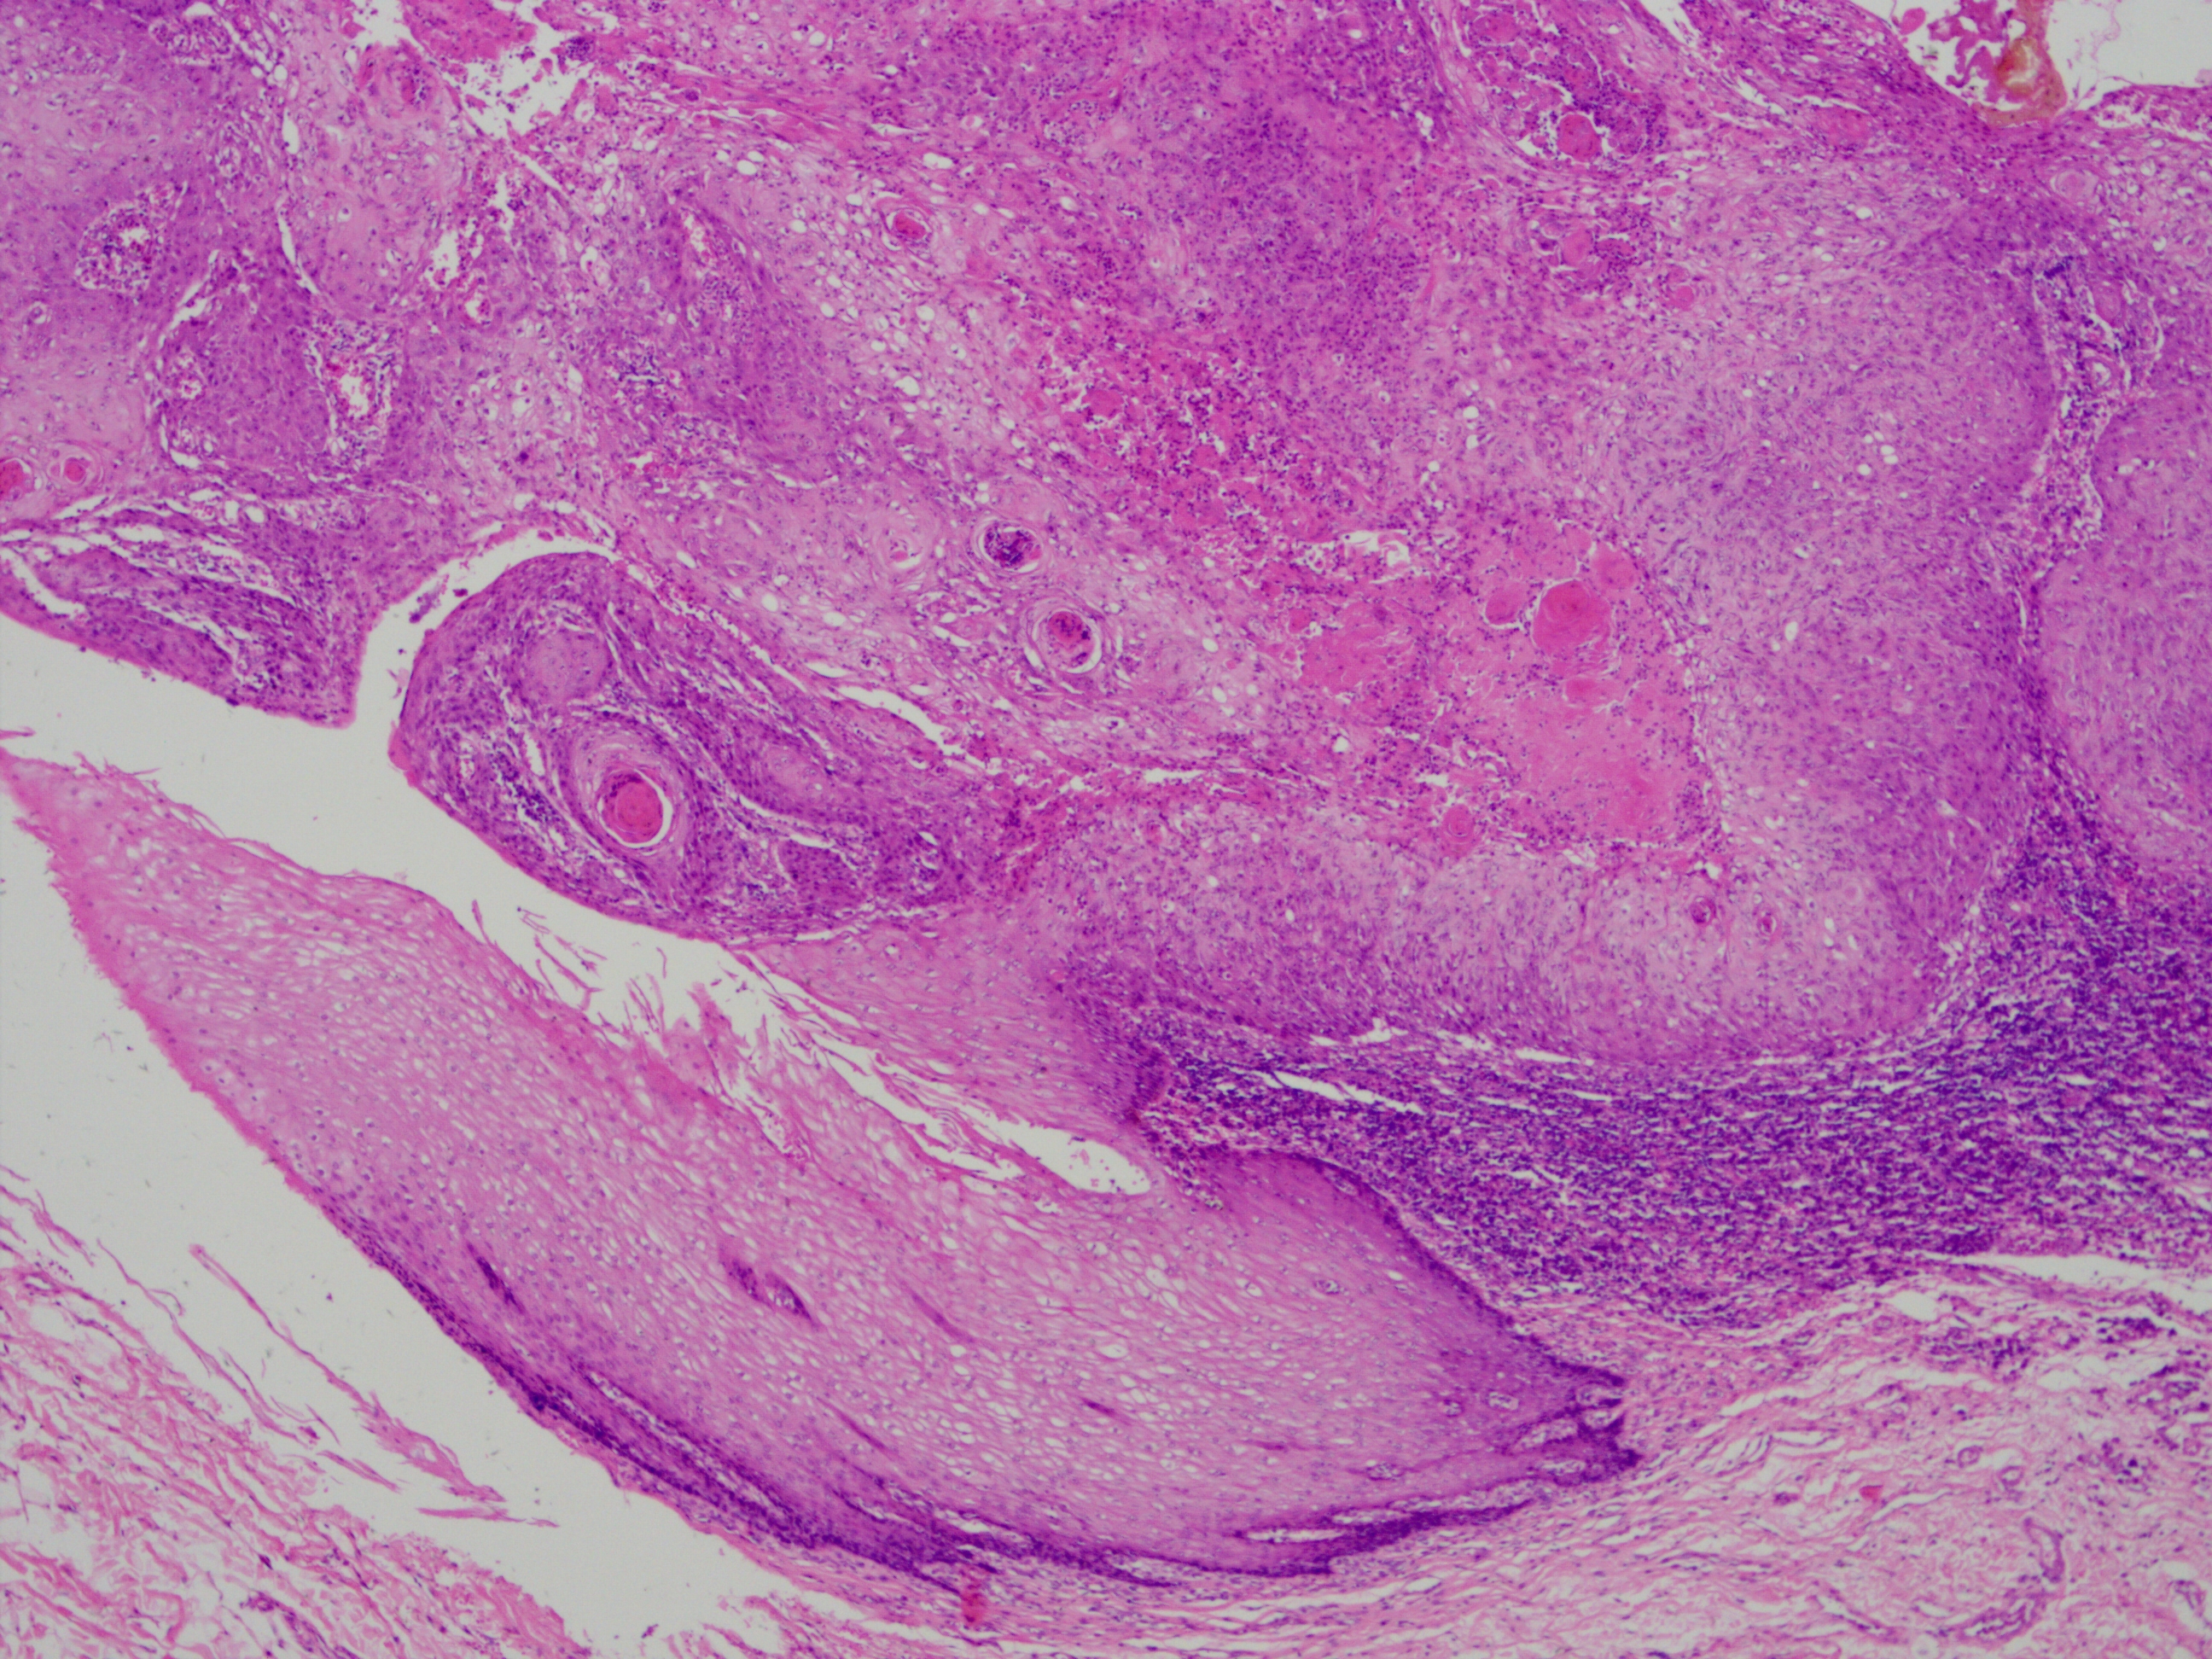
Above: 4× objective.
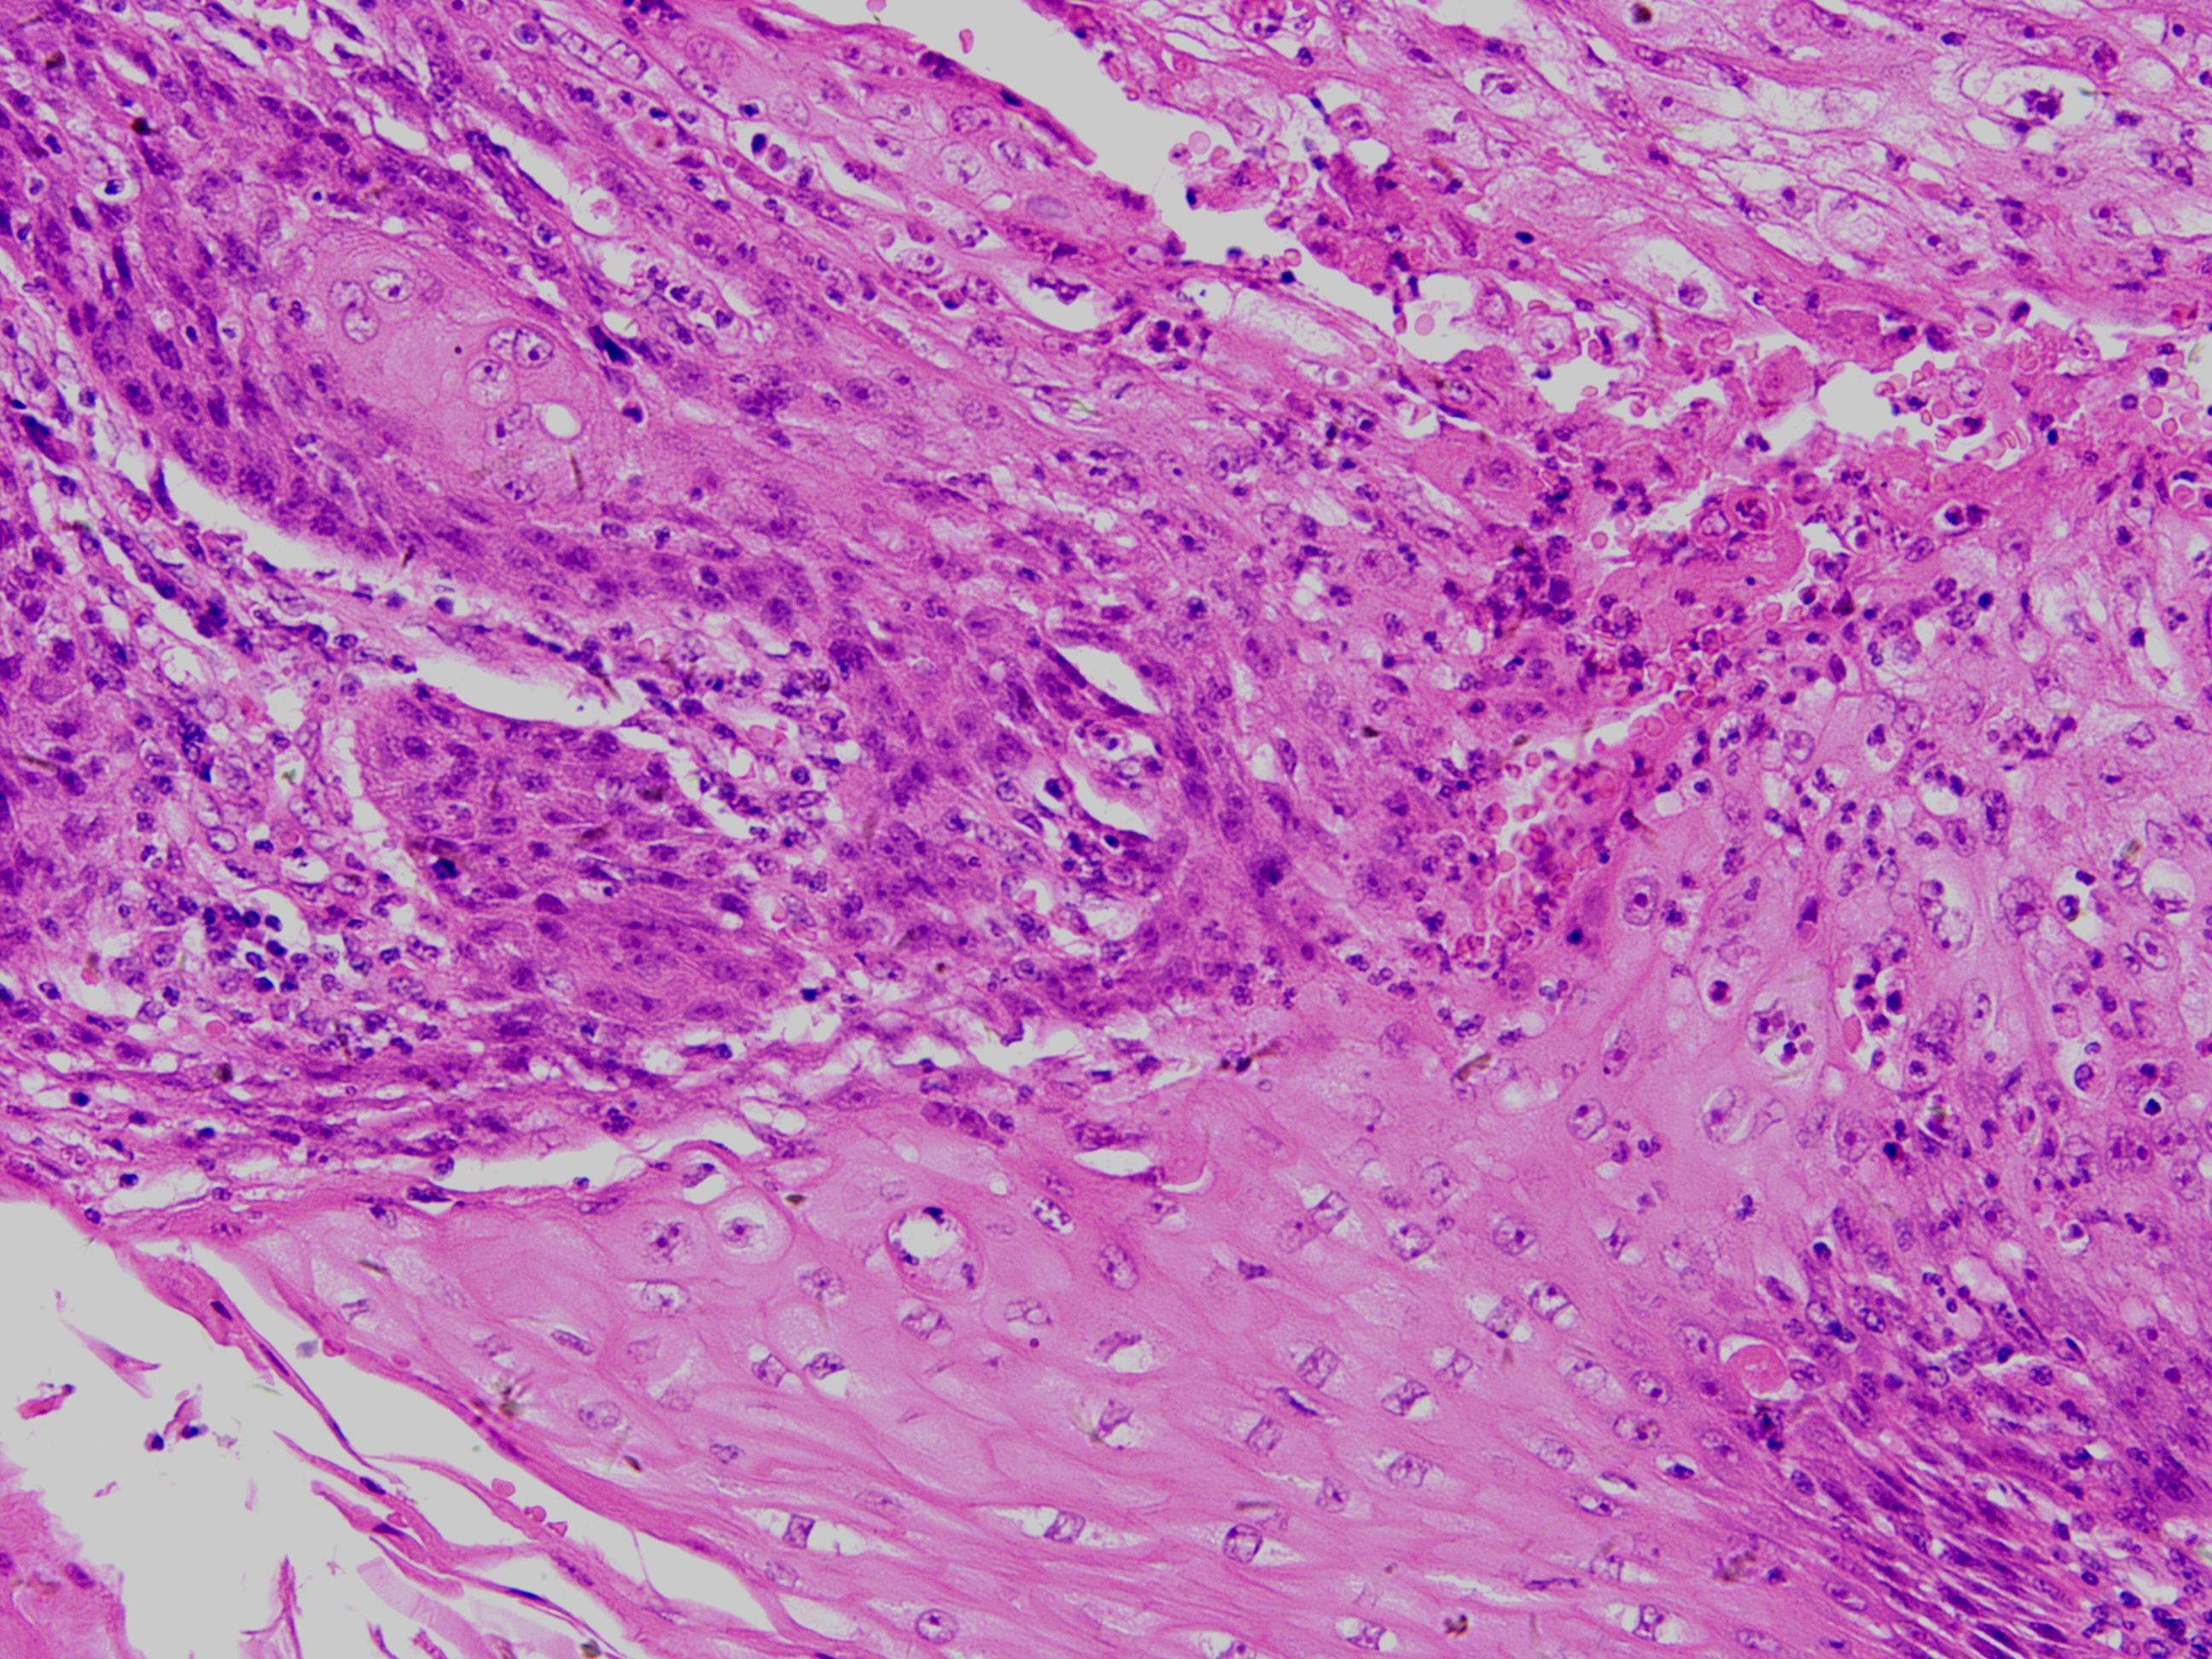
Above: 20× objective.
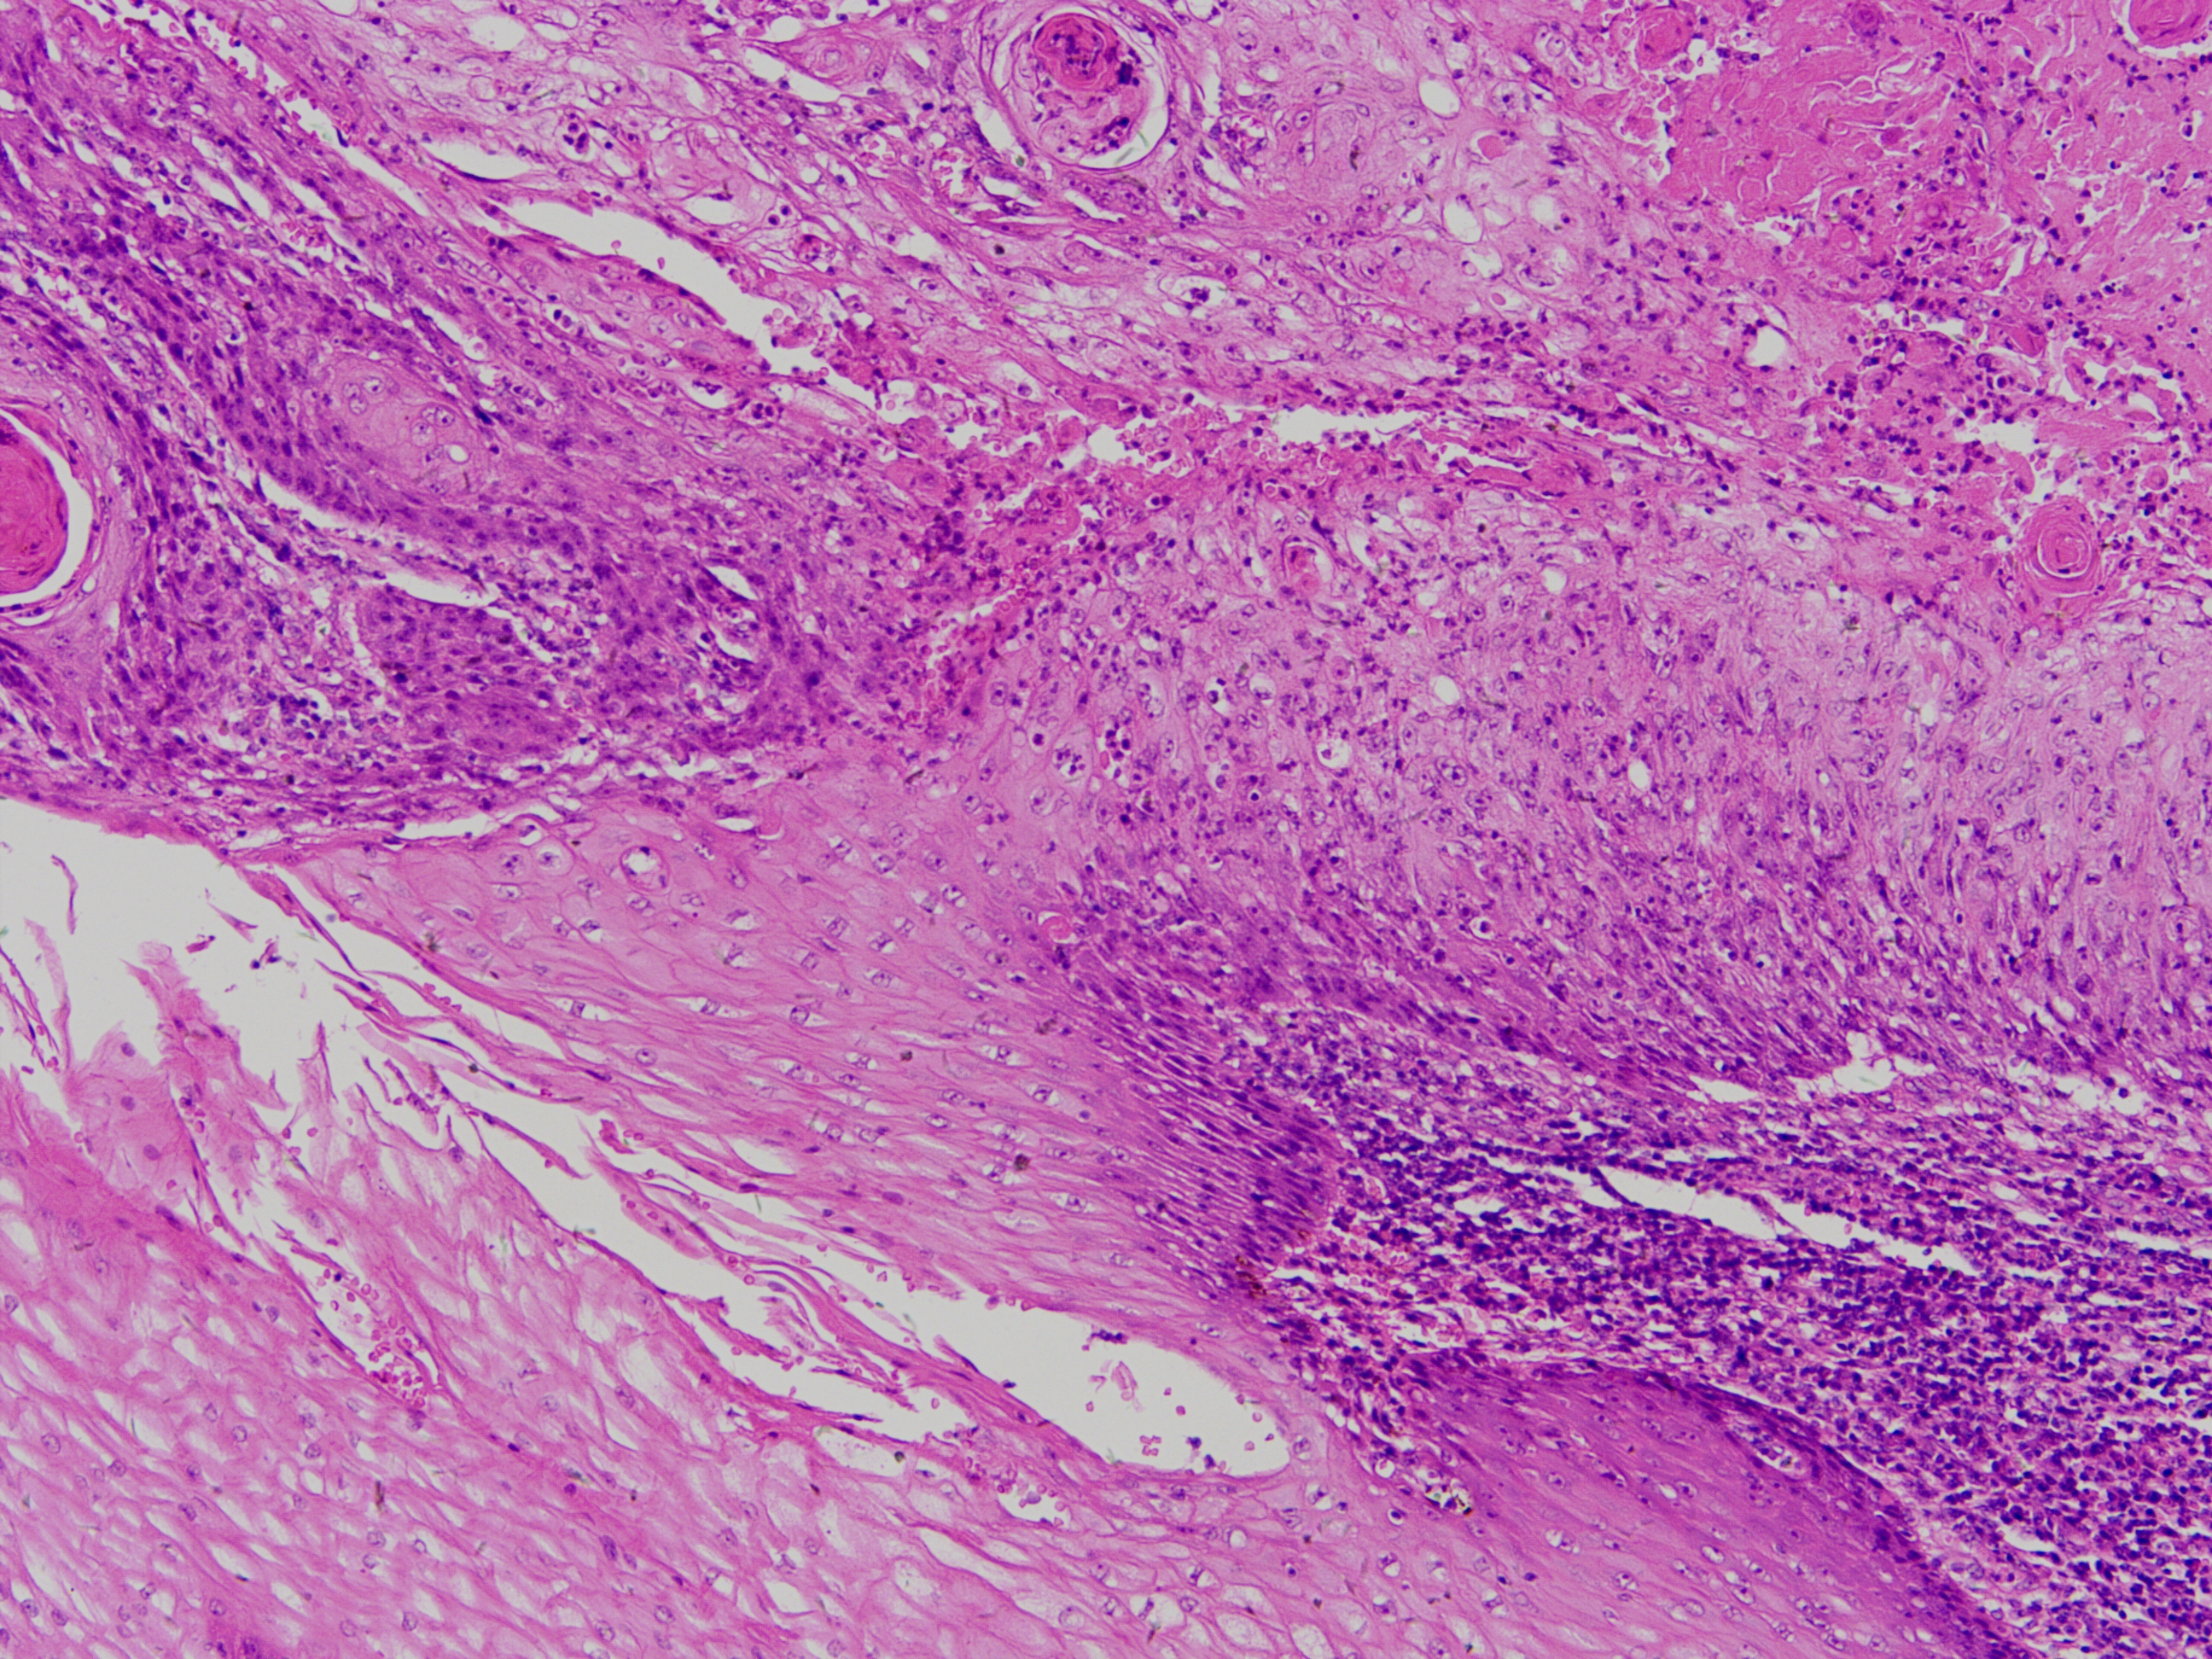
Above: 10× objective.
Light microscopy, hematoxylin and eosin stain, tissue from the buccal mucosa. In view is the lesion.
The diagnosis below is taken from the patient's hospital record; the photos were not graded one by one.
Diagnosis: squamous cell carcinoma
Differentiation: well differentiated